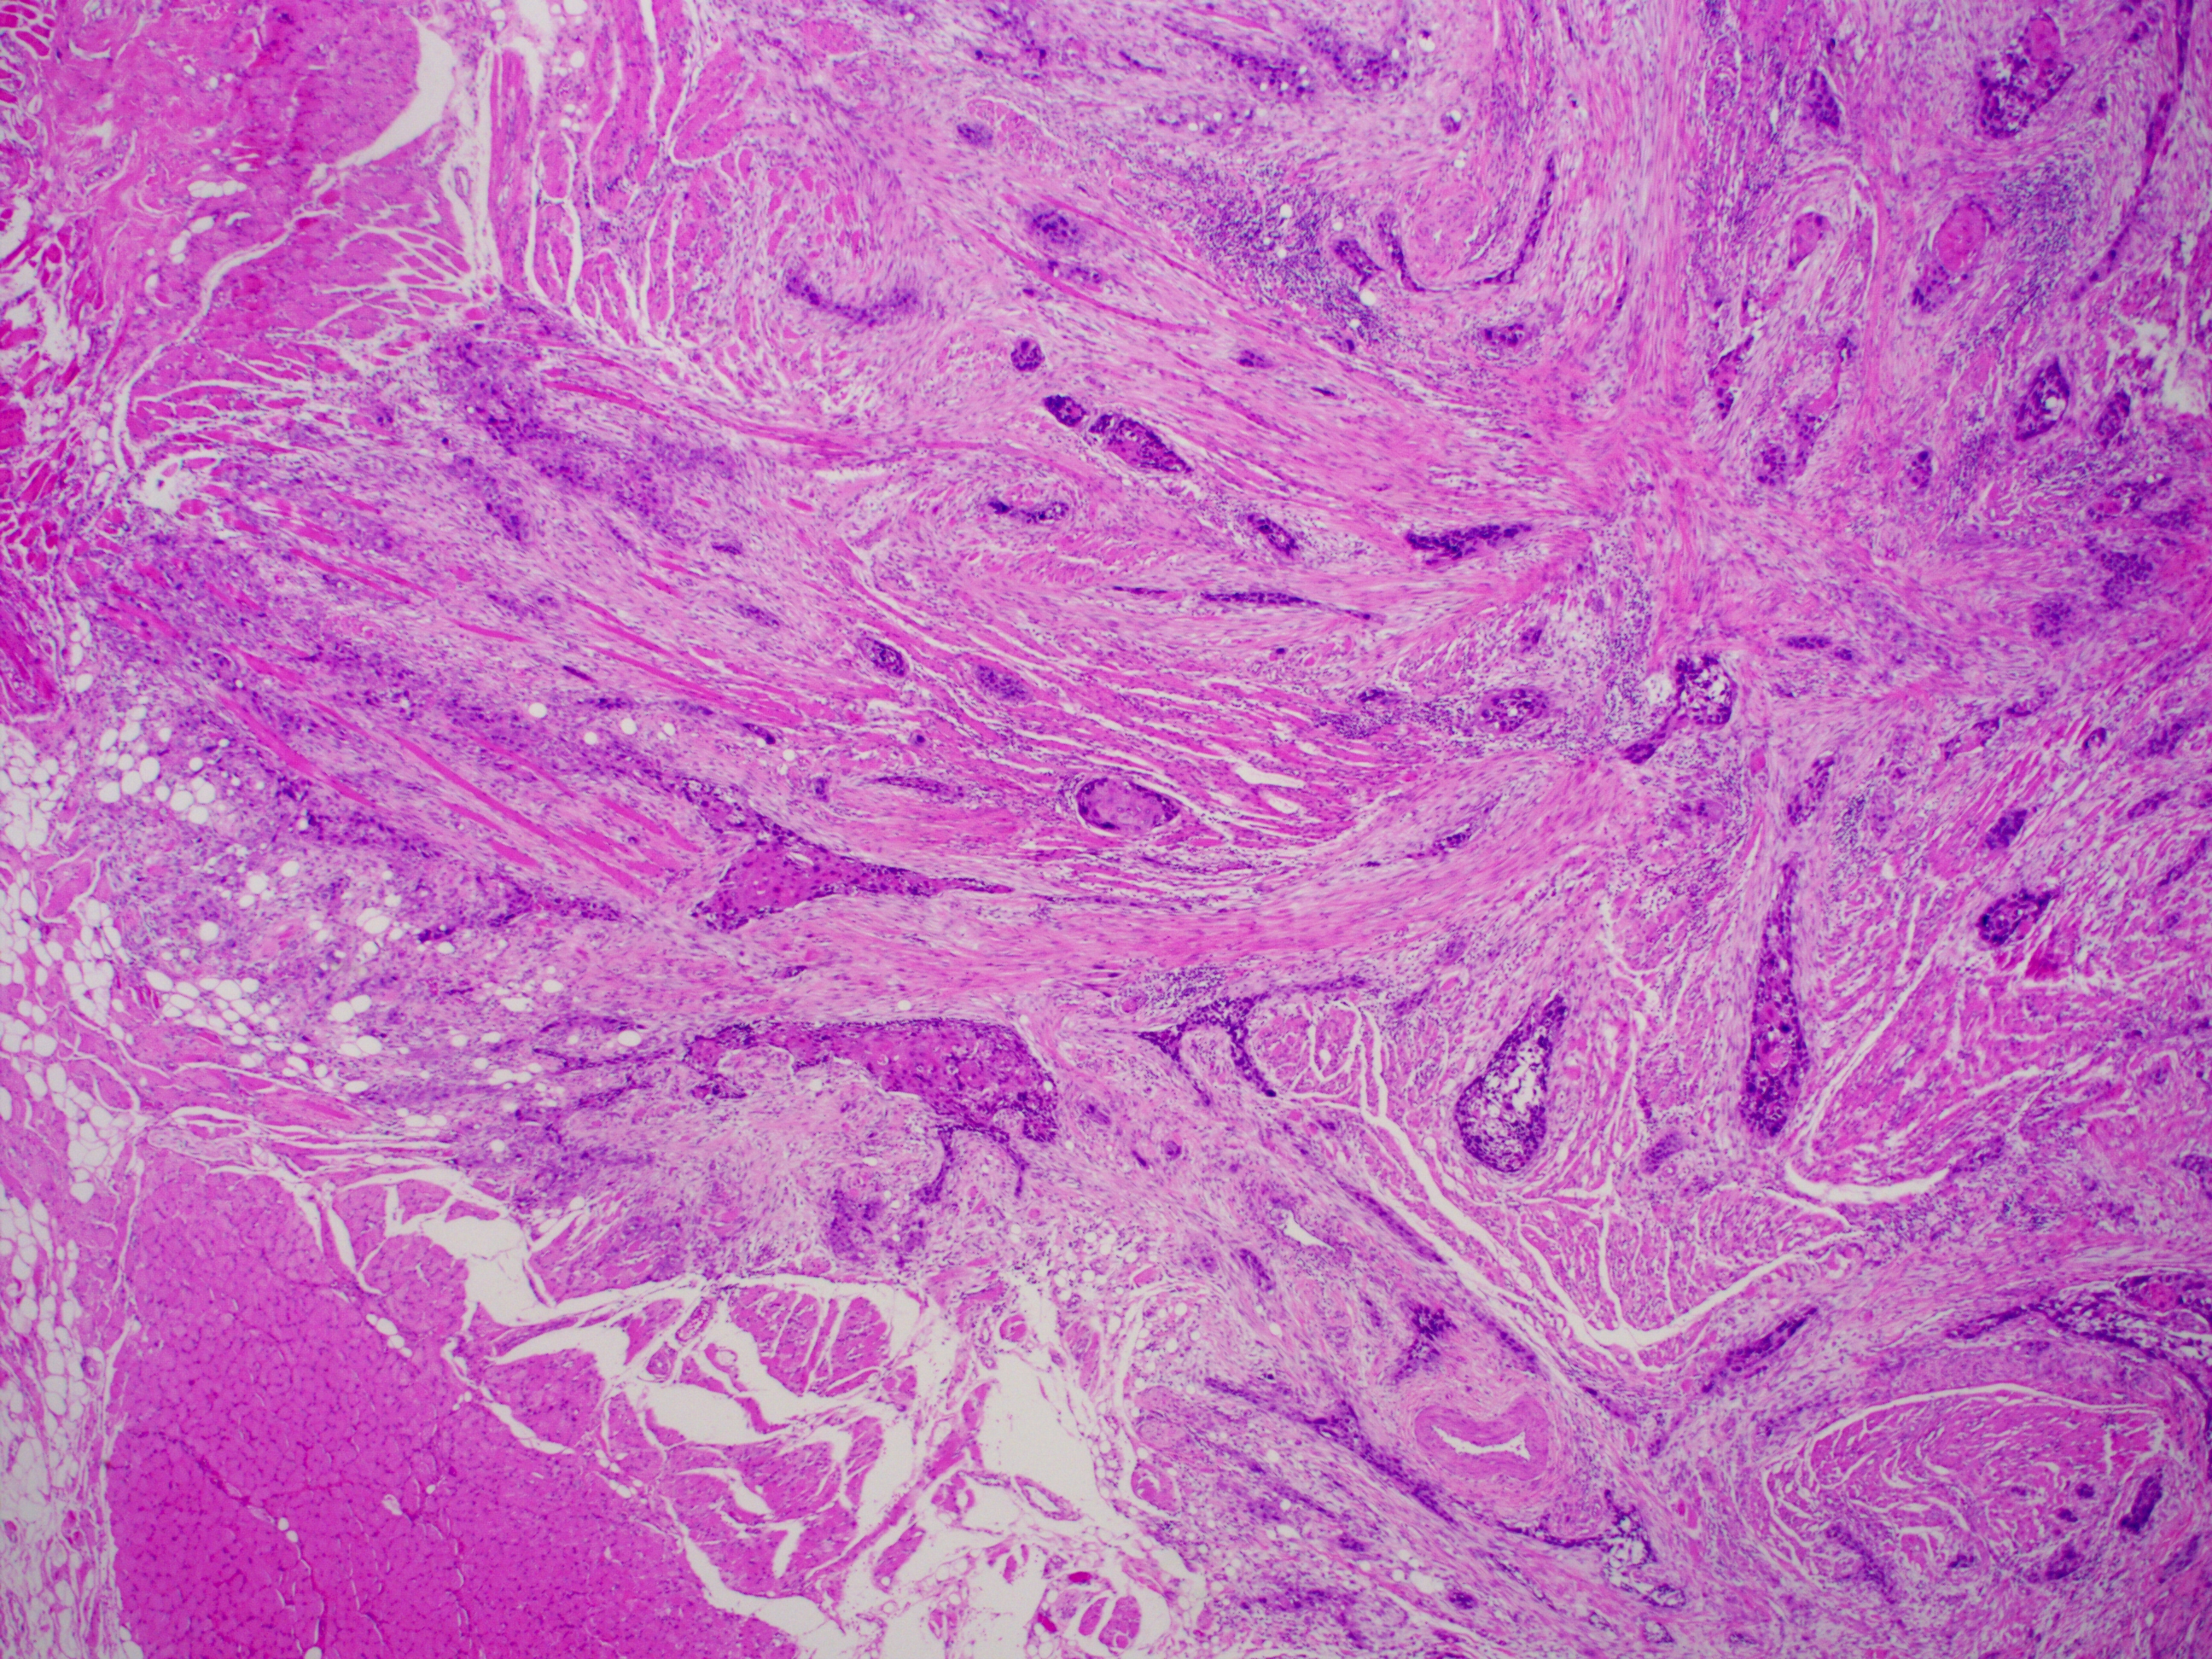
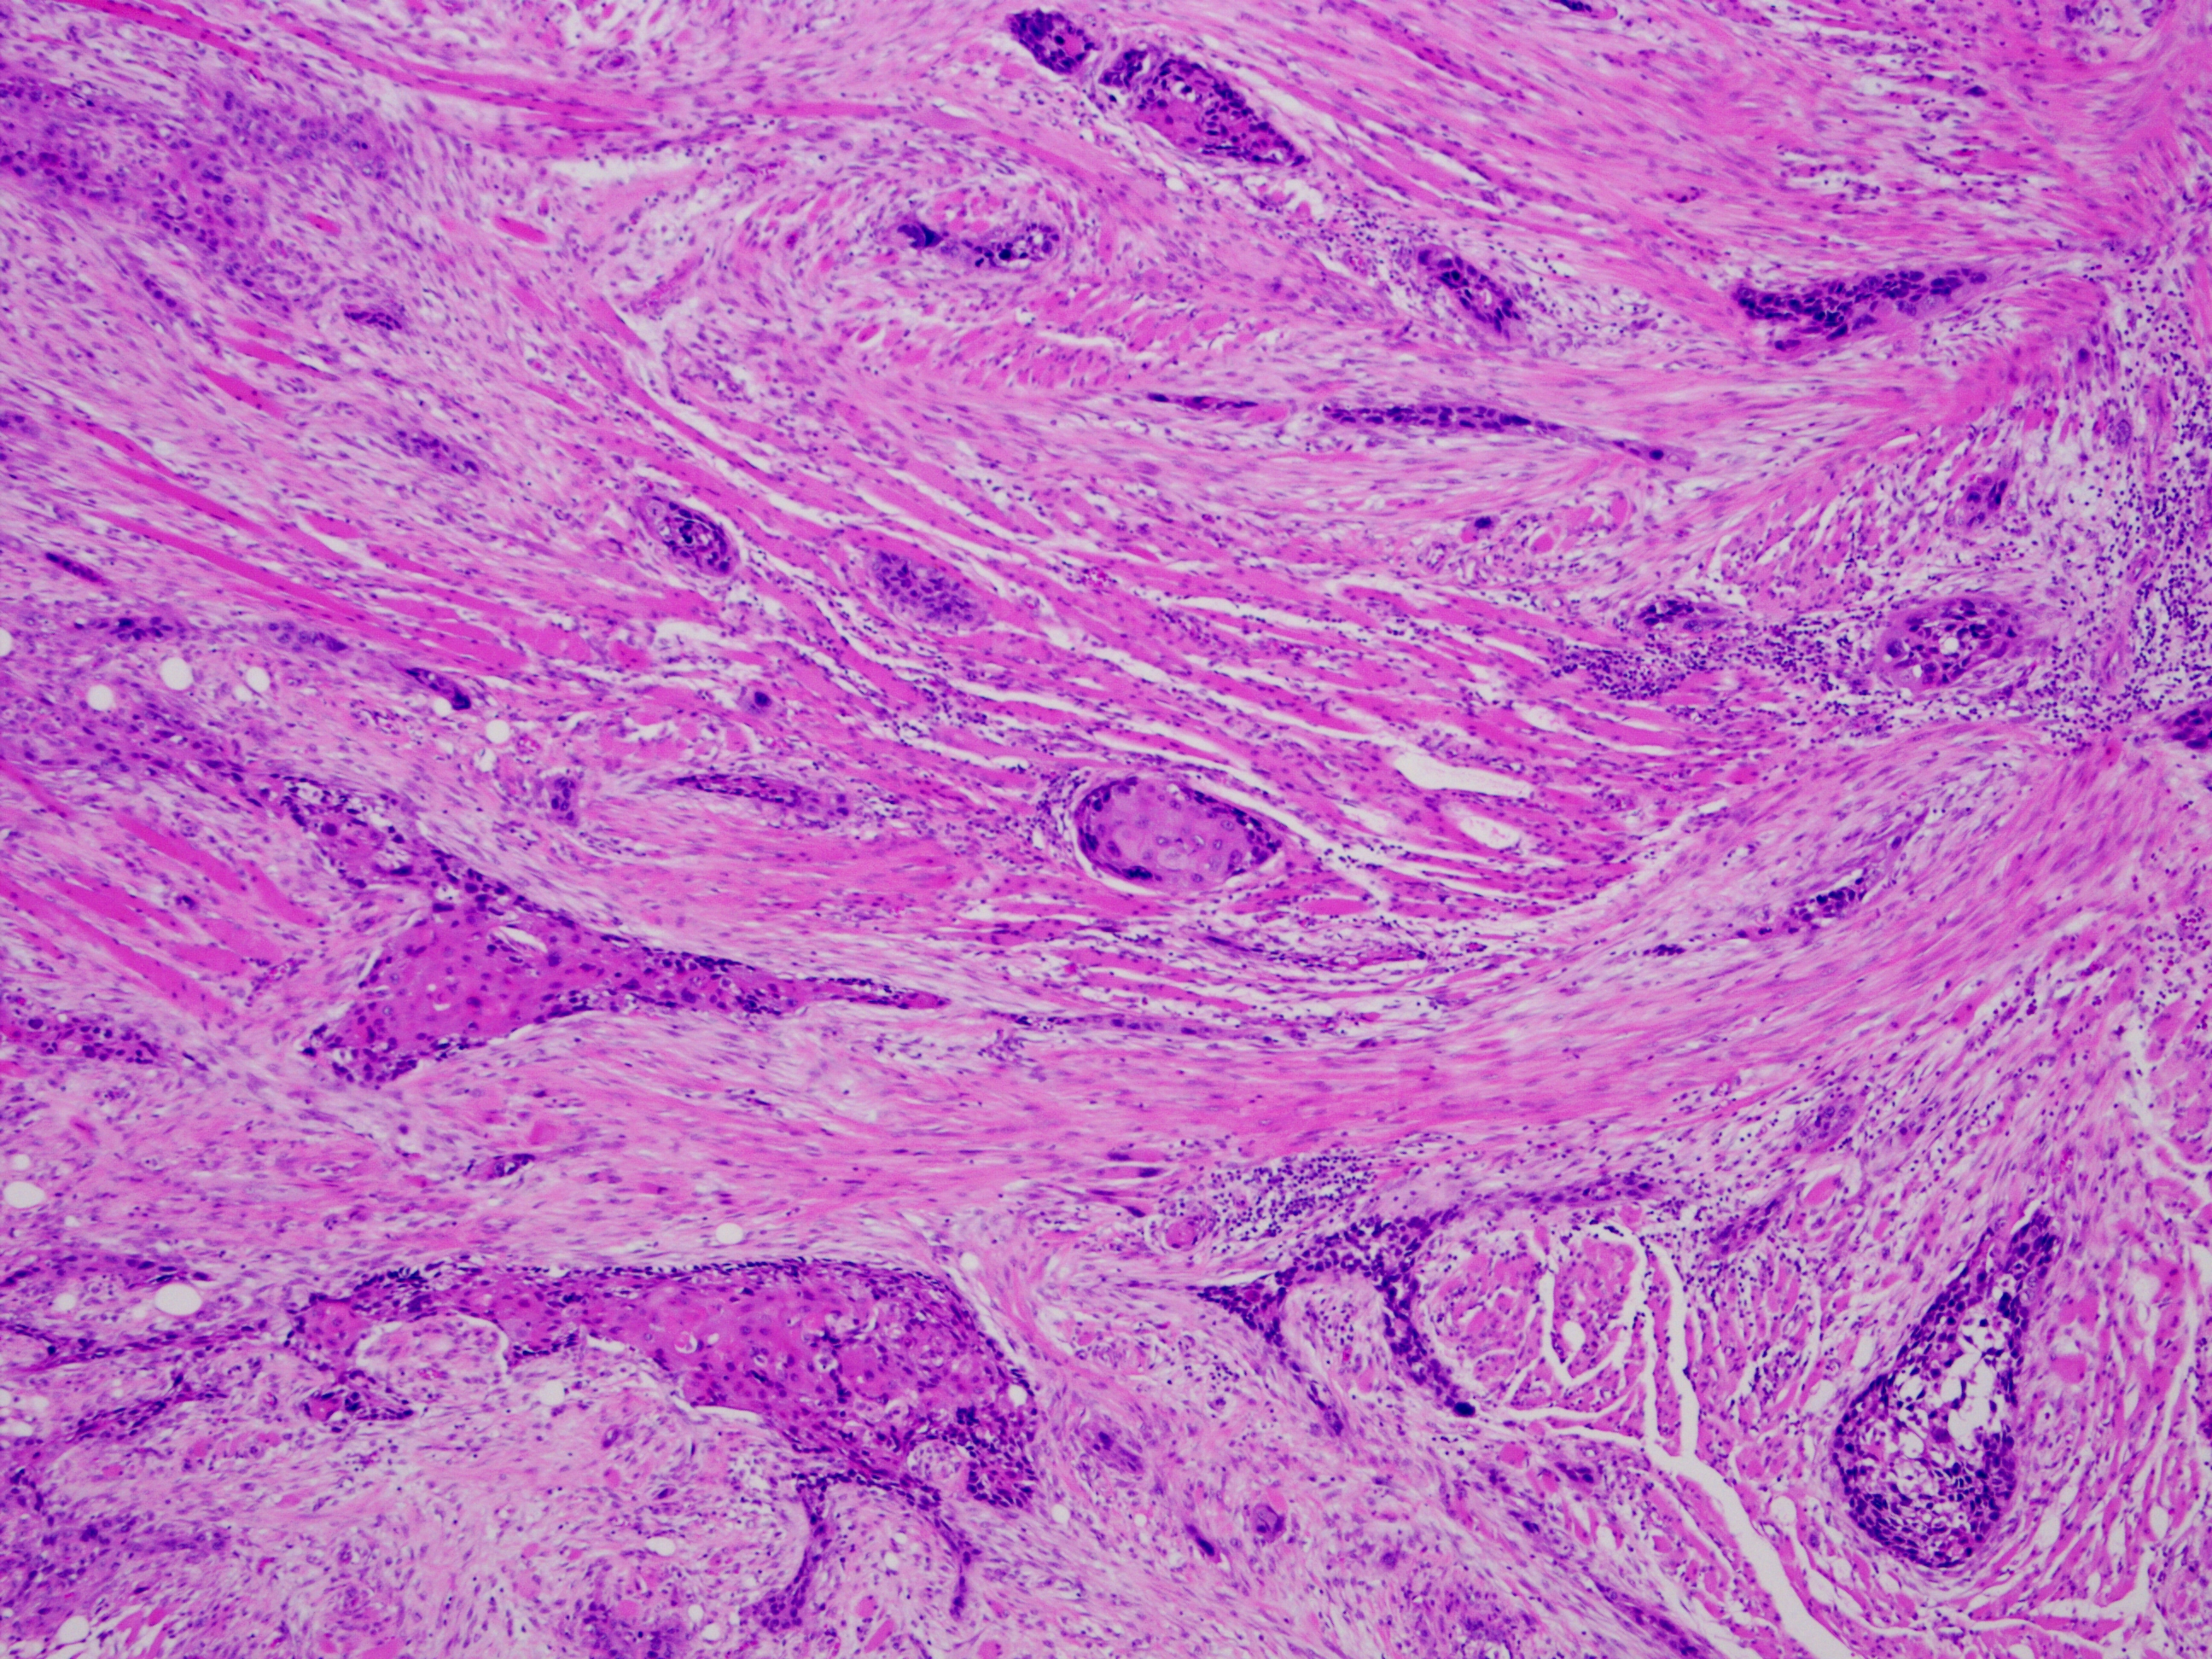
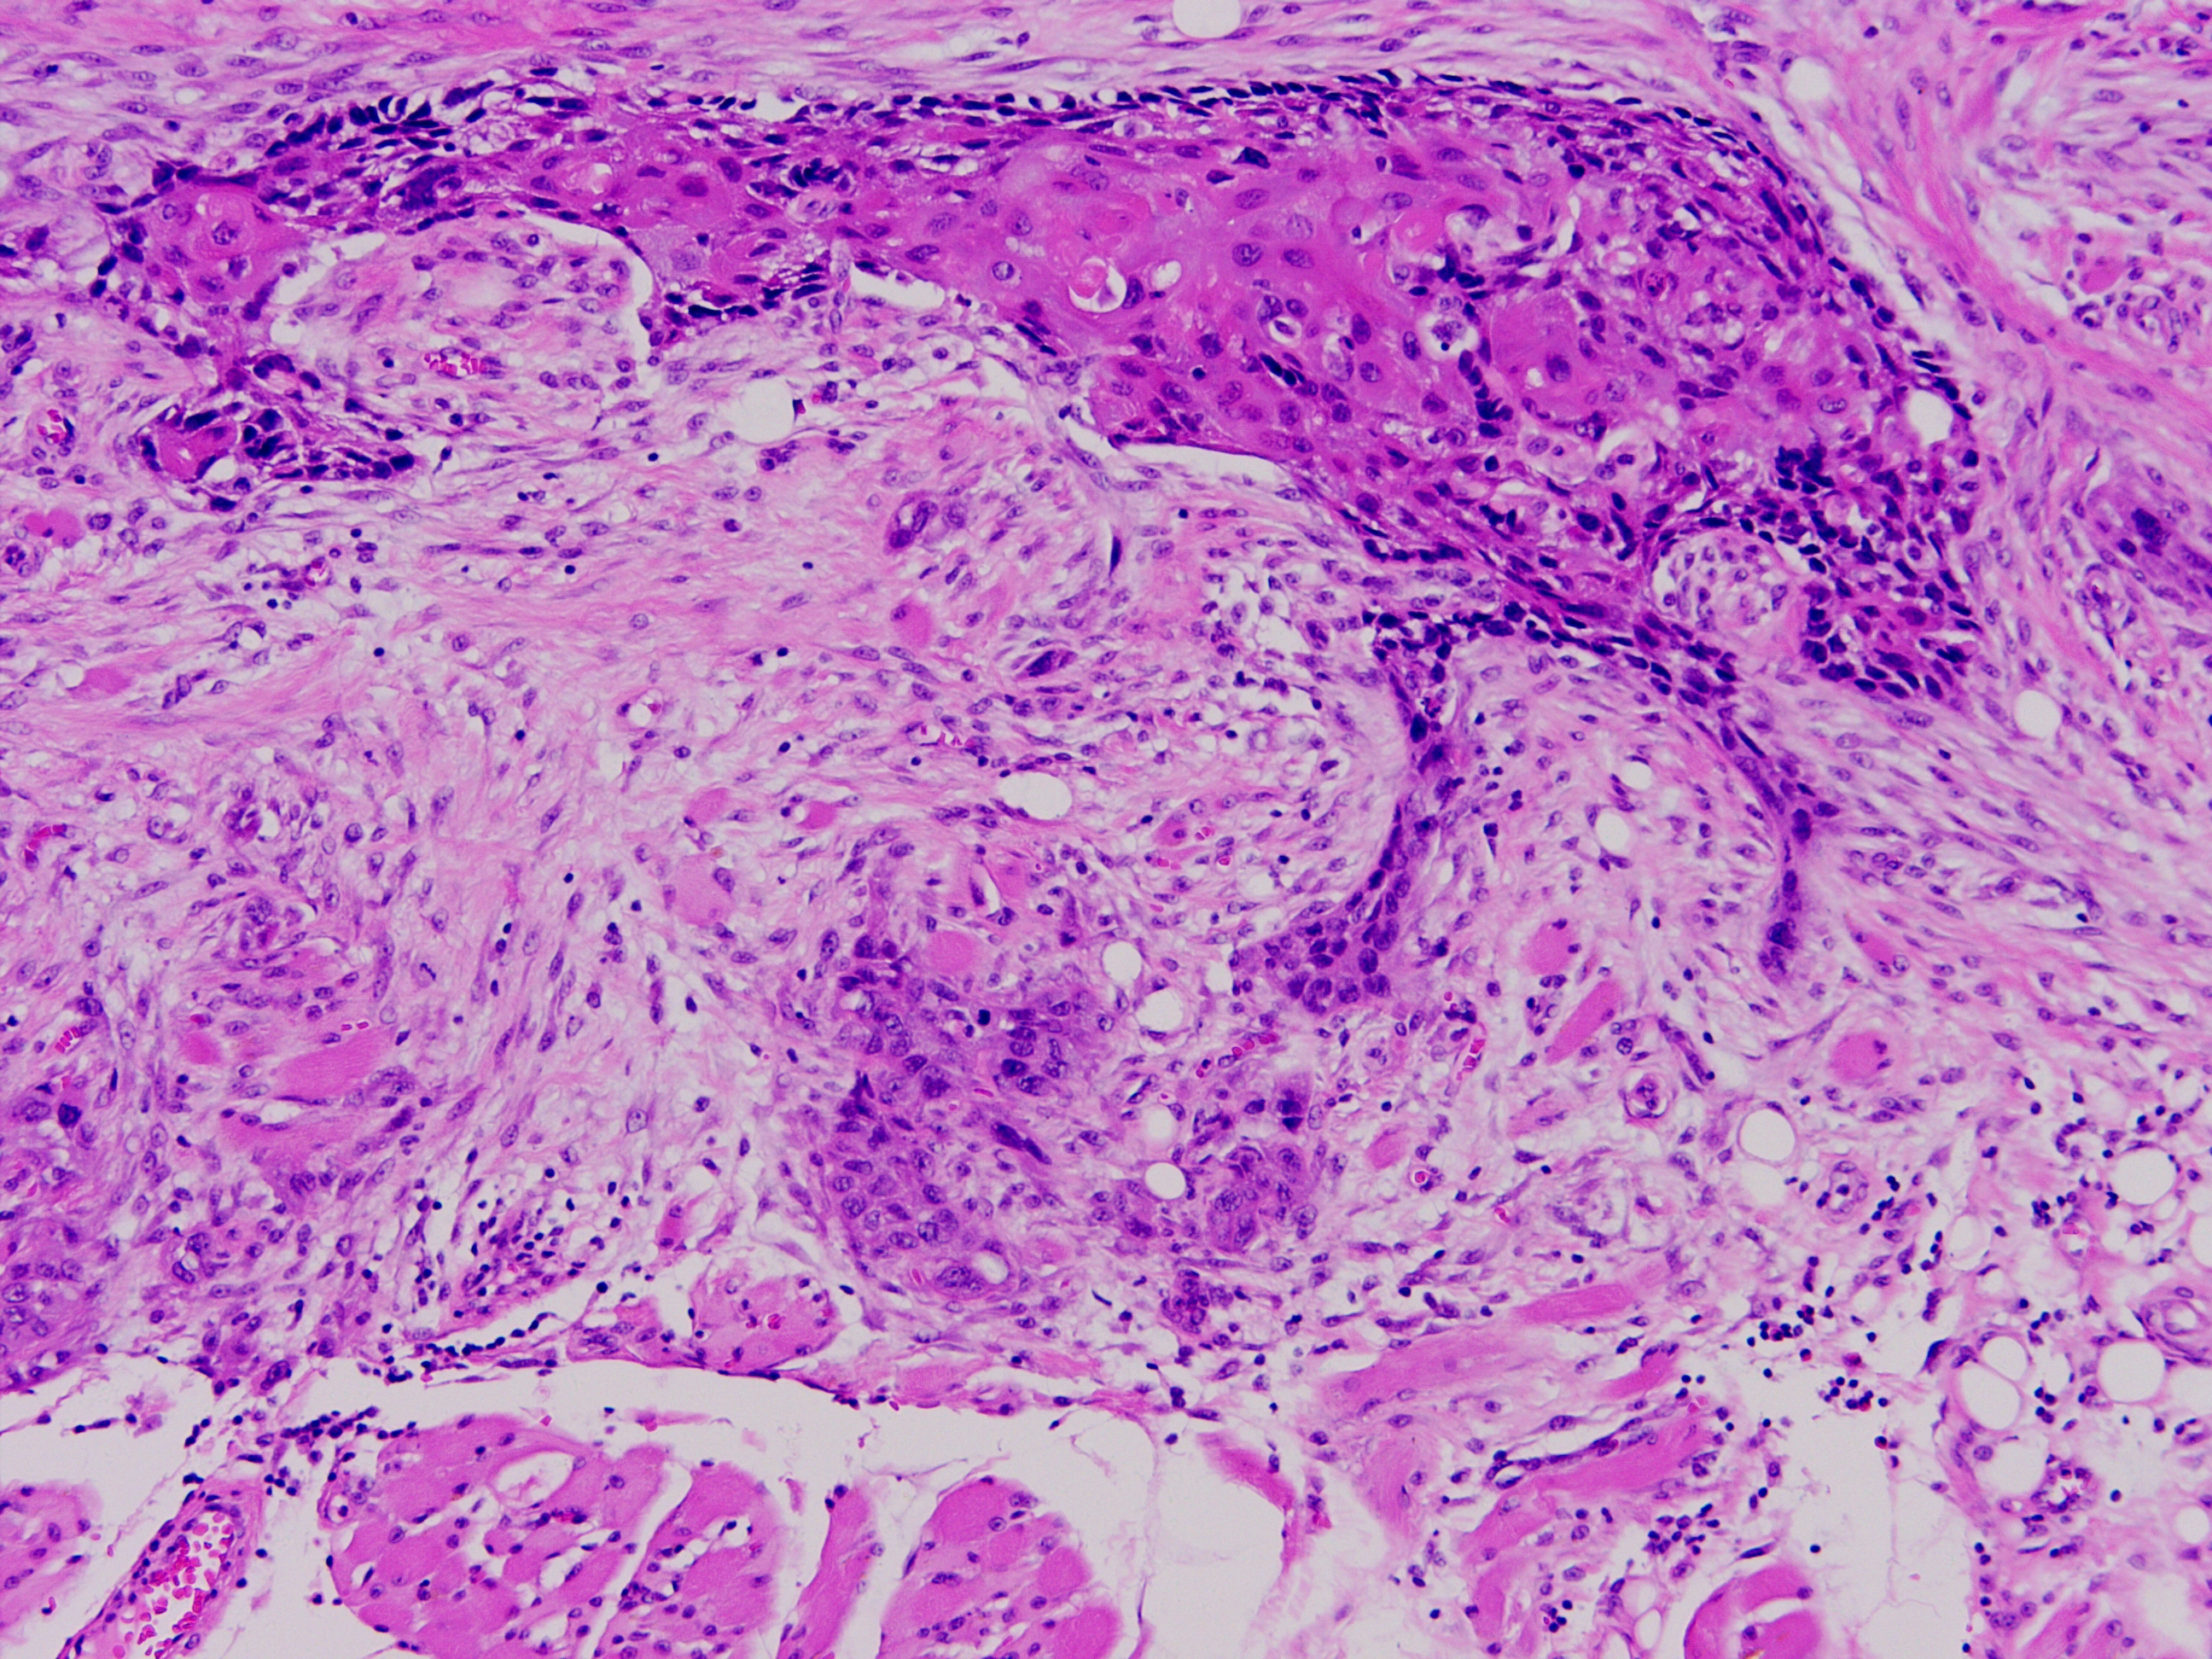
Paraffin section from the tongue, H&E: three views of one area from the center of the lesion using 2x, 4x and 10x objectives, in that order.
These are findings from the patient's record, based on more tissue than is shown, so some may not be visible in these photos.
{"diagnosis": "squamous cell carcinoma", "differentiation": "poorly differentiated", "recorded_in_chart": {"vascular_invasion": false, "perineural_invasion": true, "lymph_node_metastasis": false, "resection_margin": "negative"}}